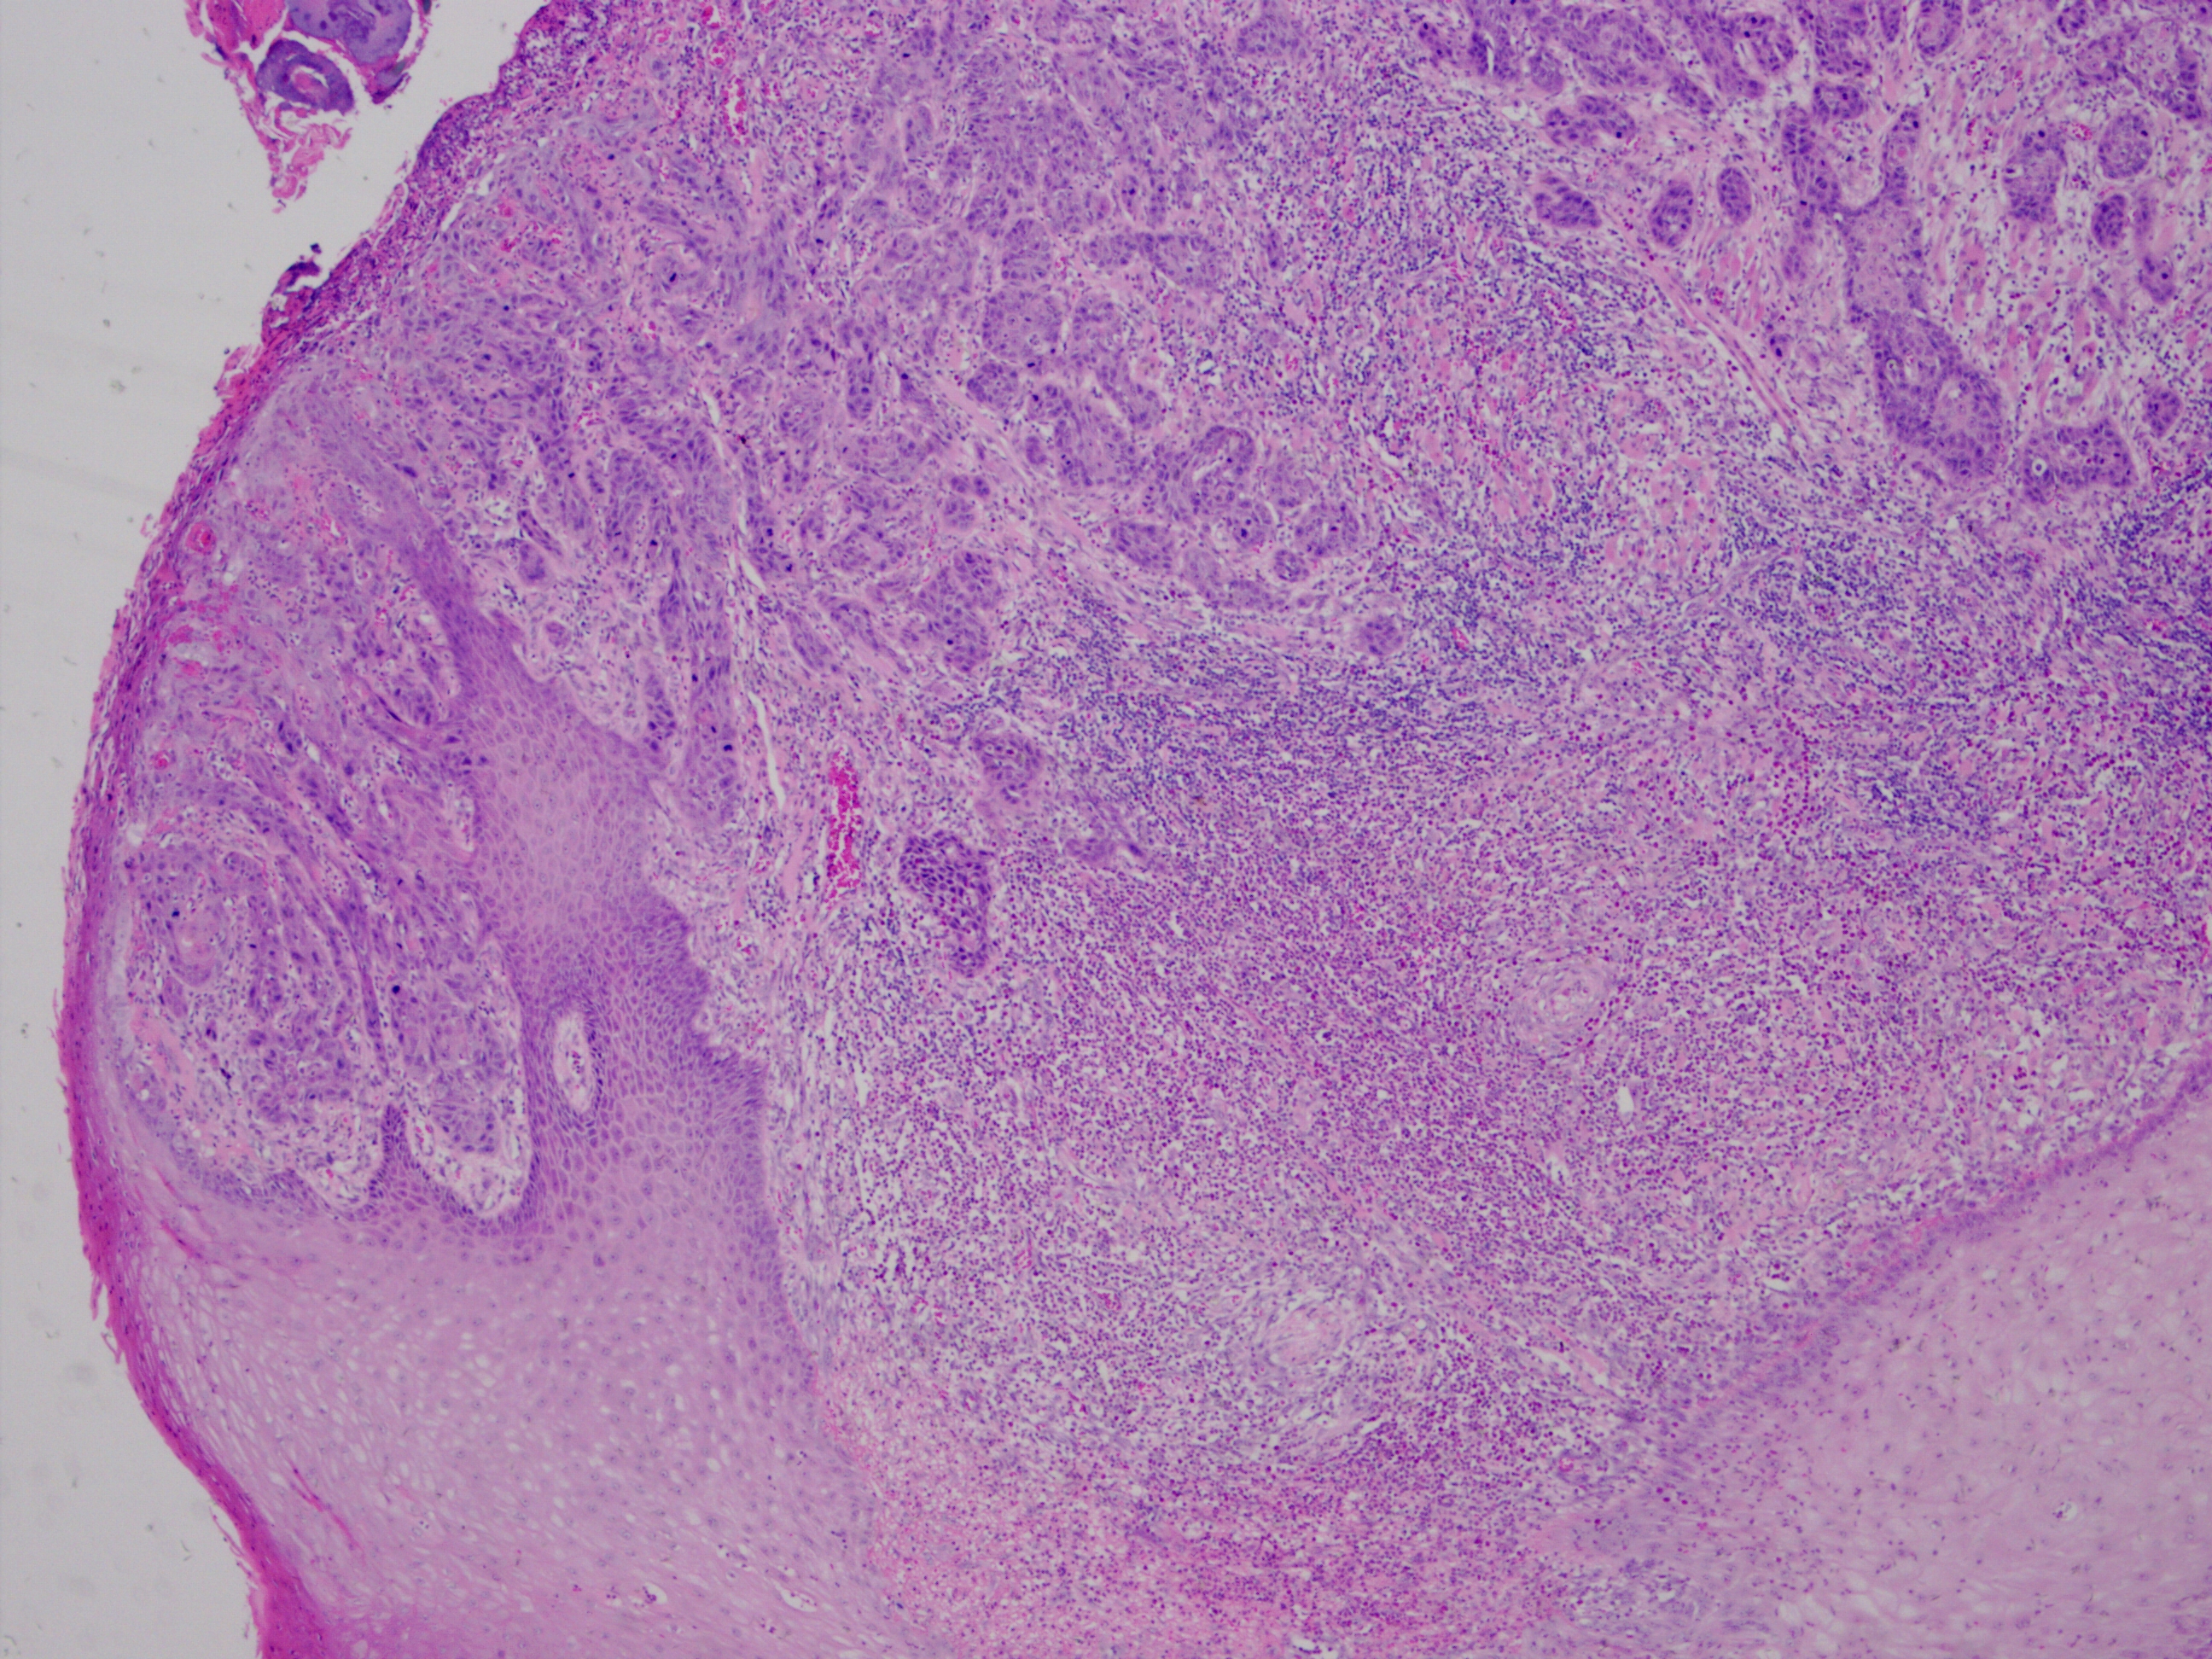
Image 1: H&E stain, 4× objective.
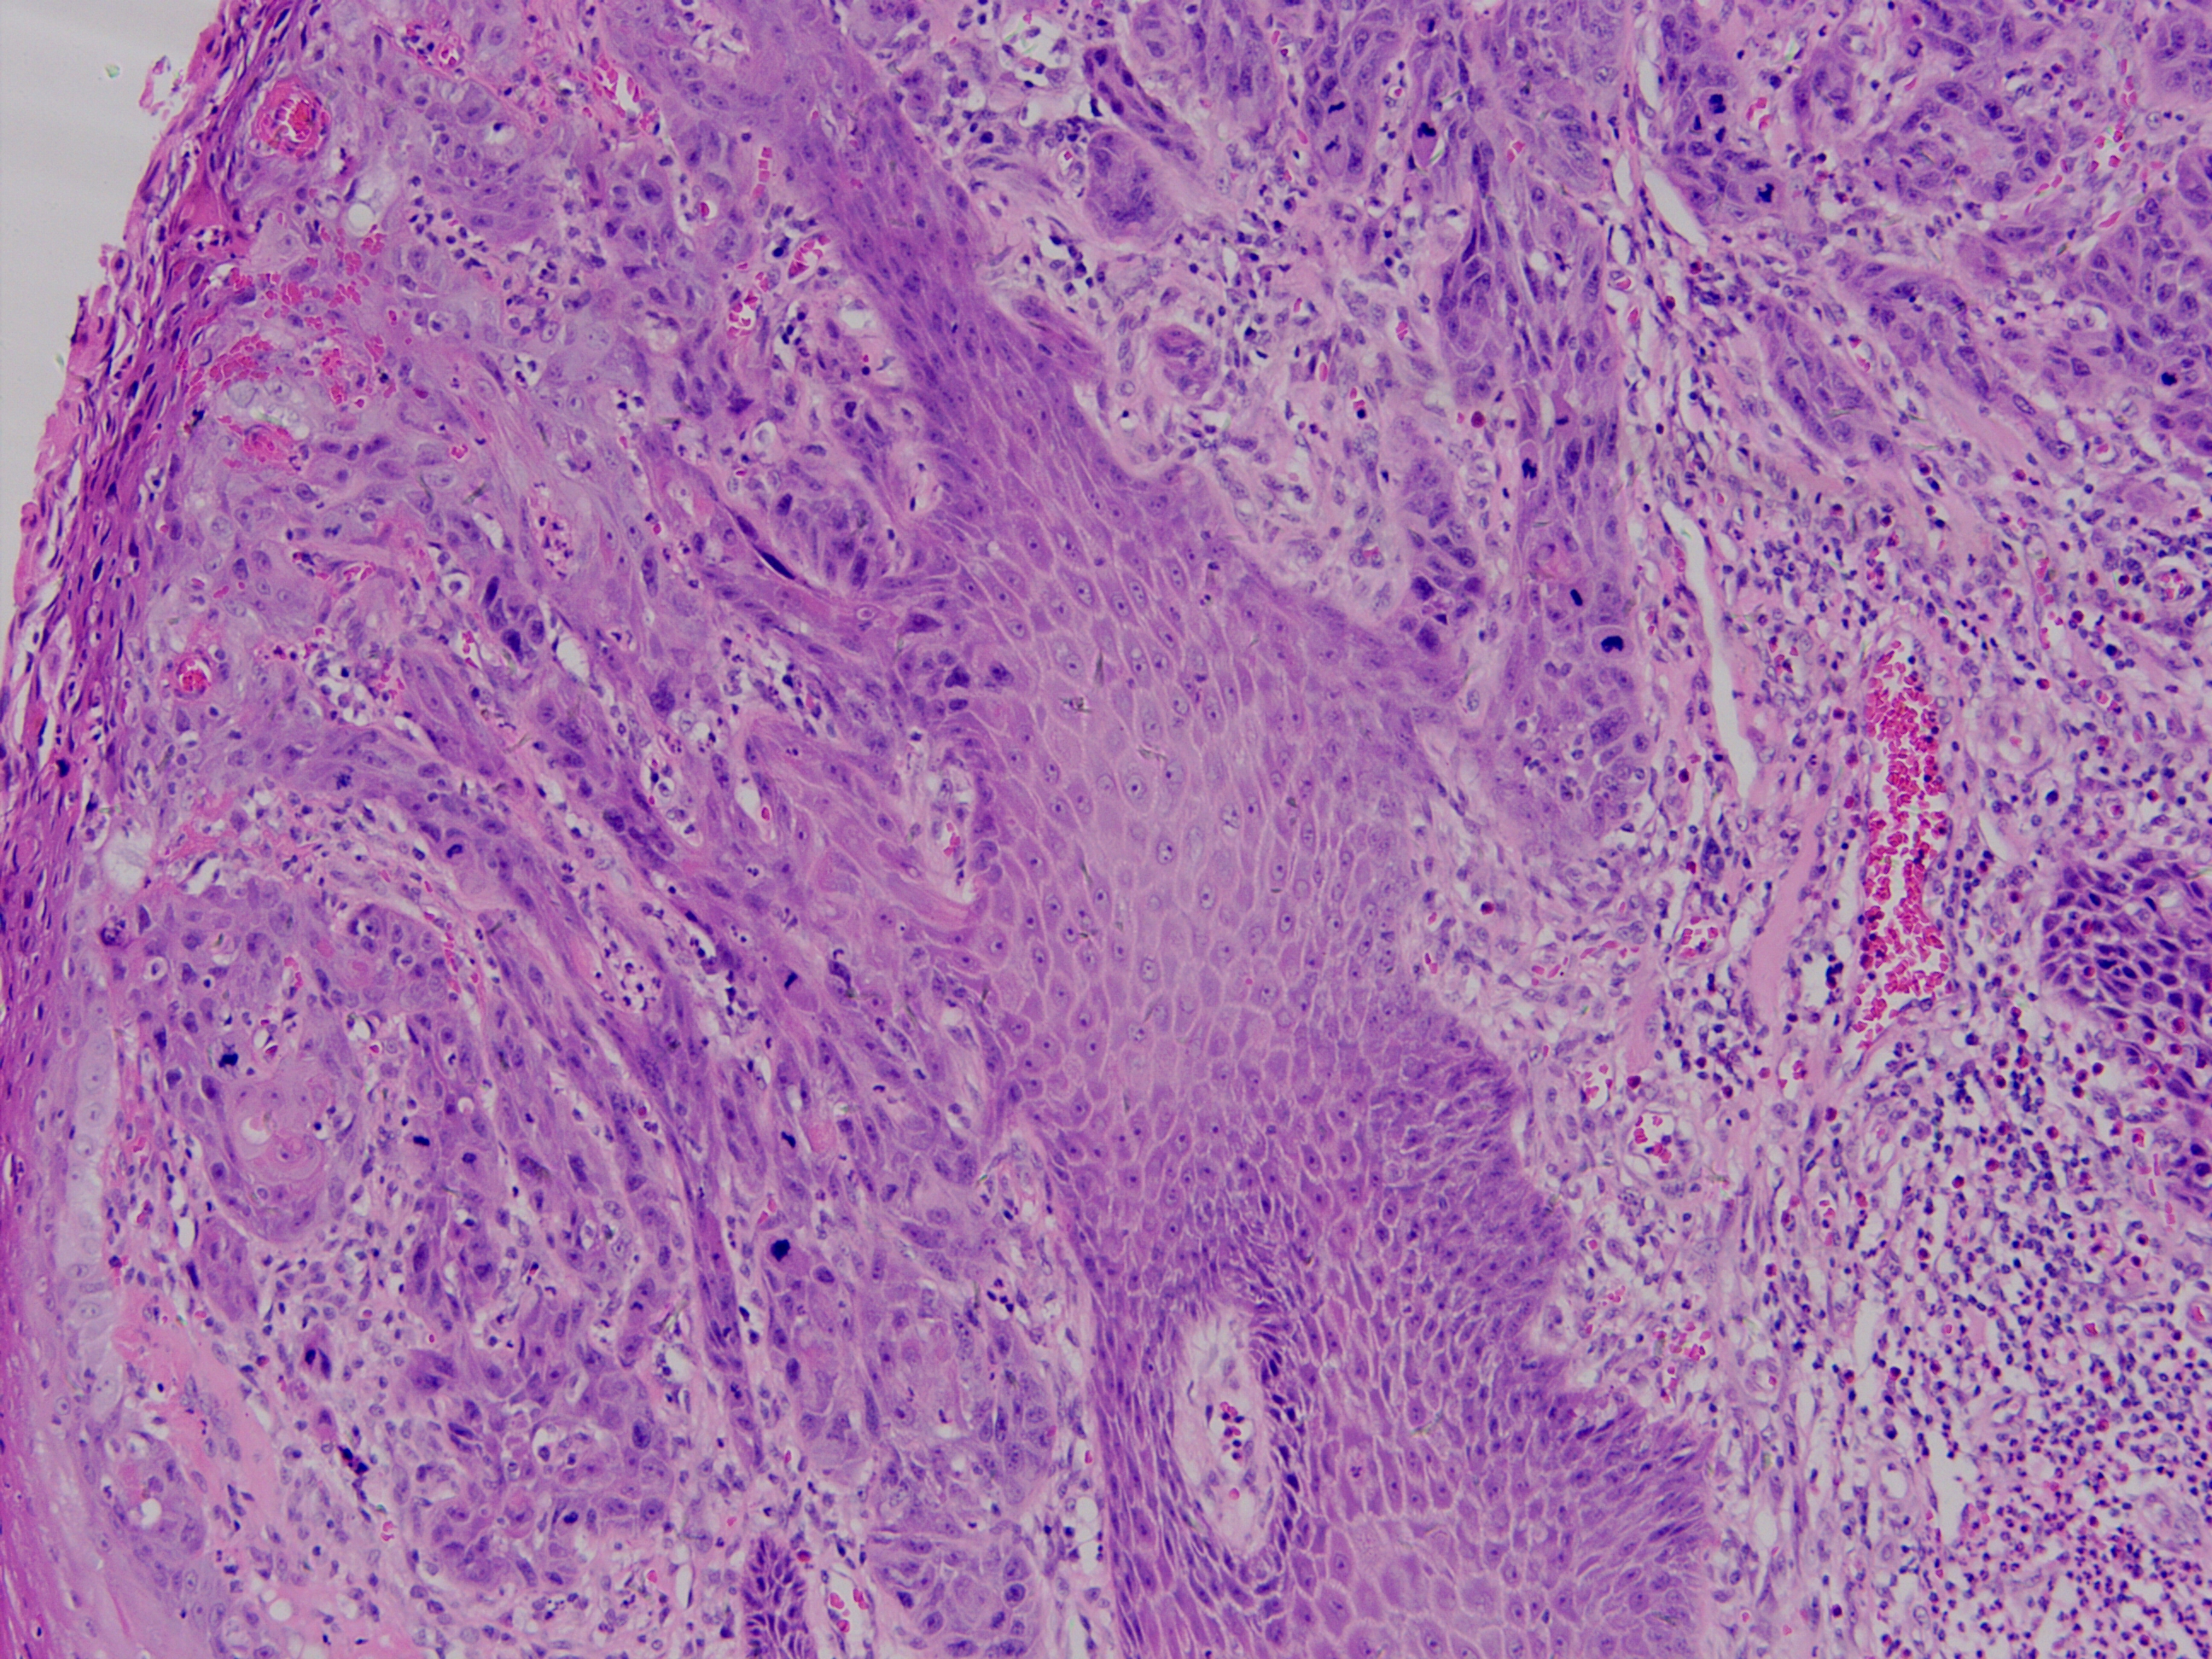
Image 2: H&E stain, 10× objective.
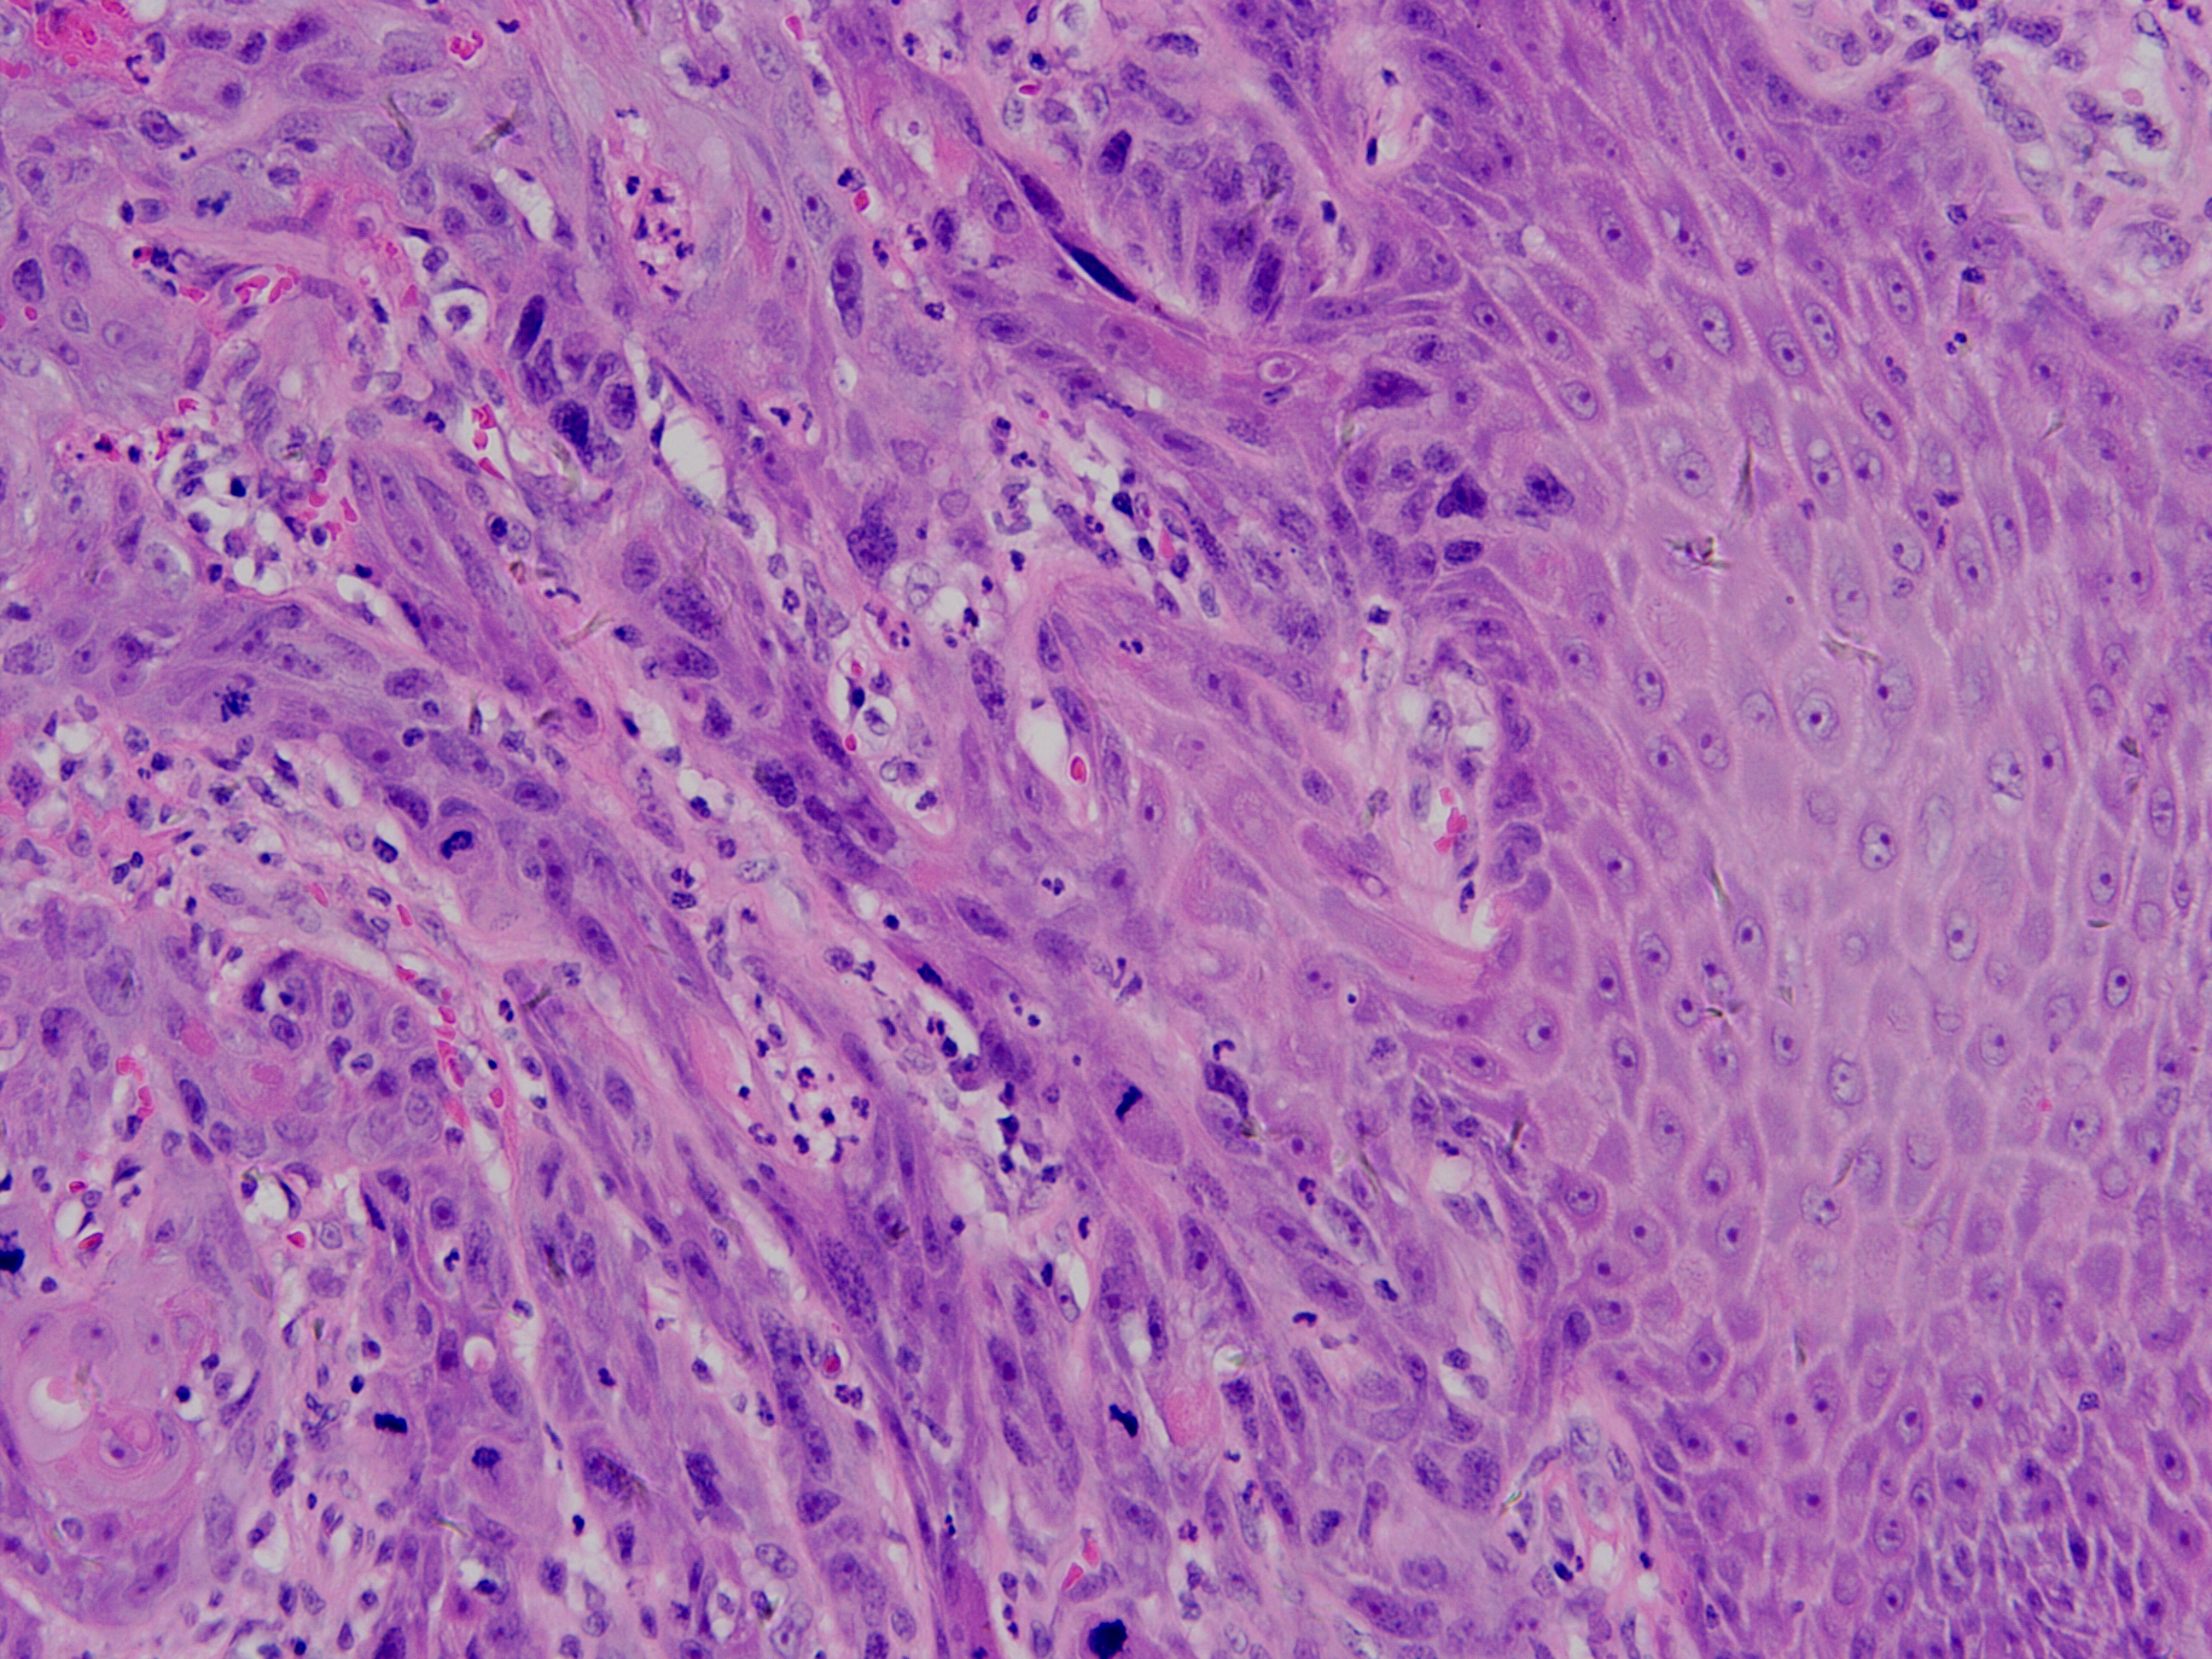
Image 3: H&E stain, 20× objective.
Three views of one area: a lesion removed from the tongue, stained with H&E, showing the lesion.
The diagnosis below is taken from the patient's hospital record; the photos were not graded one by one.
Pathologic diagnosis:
Squamous cell carcinoma (SCC), moderately differentiated.